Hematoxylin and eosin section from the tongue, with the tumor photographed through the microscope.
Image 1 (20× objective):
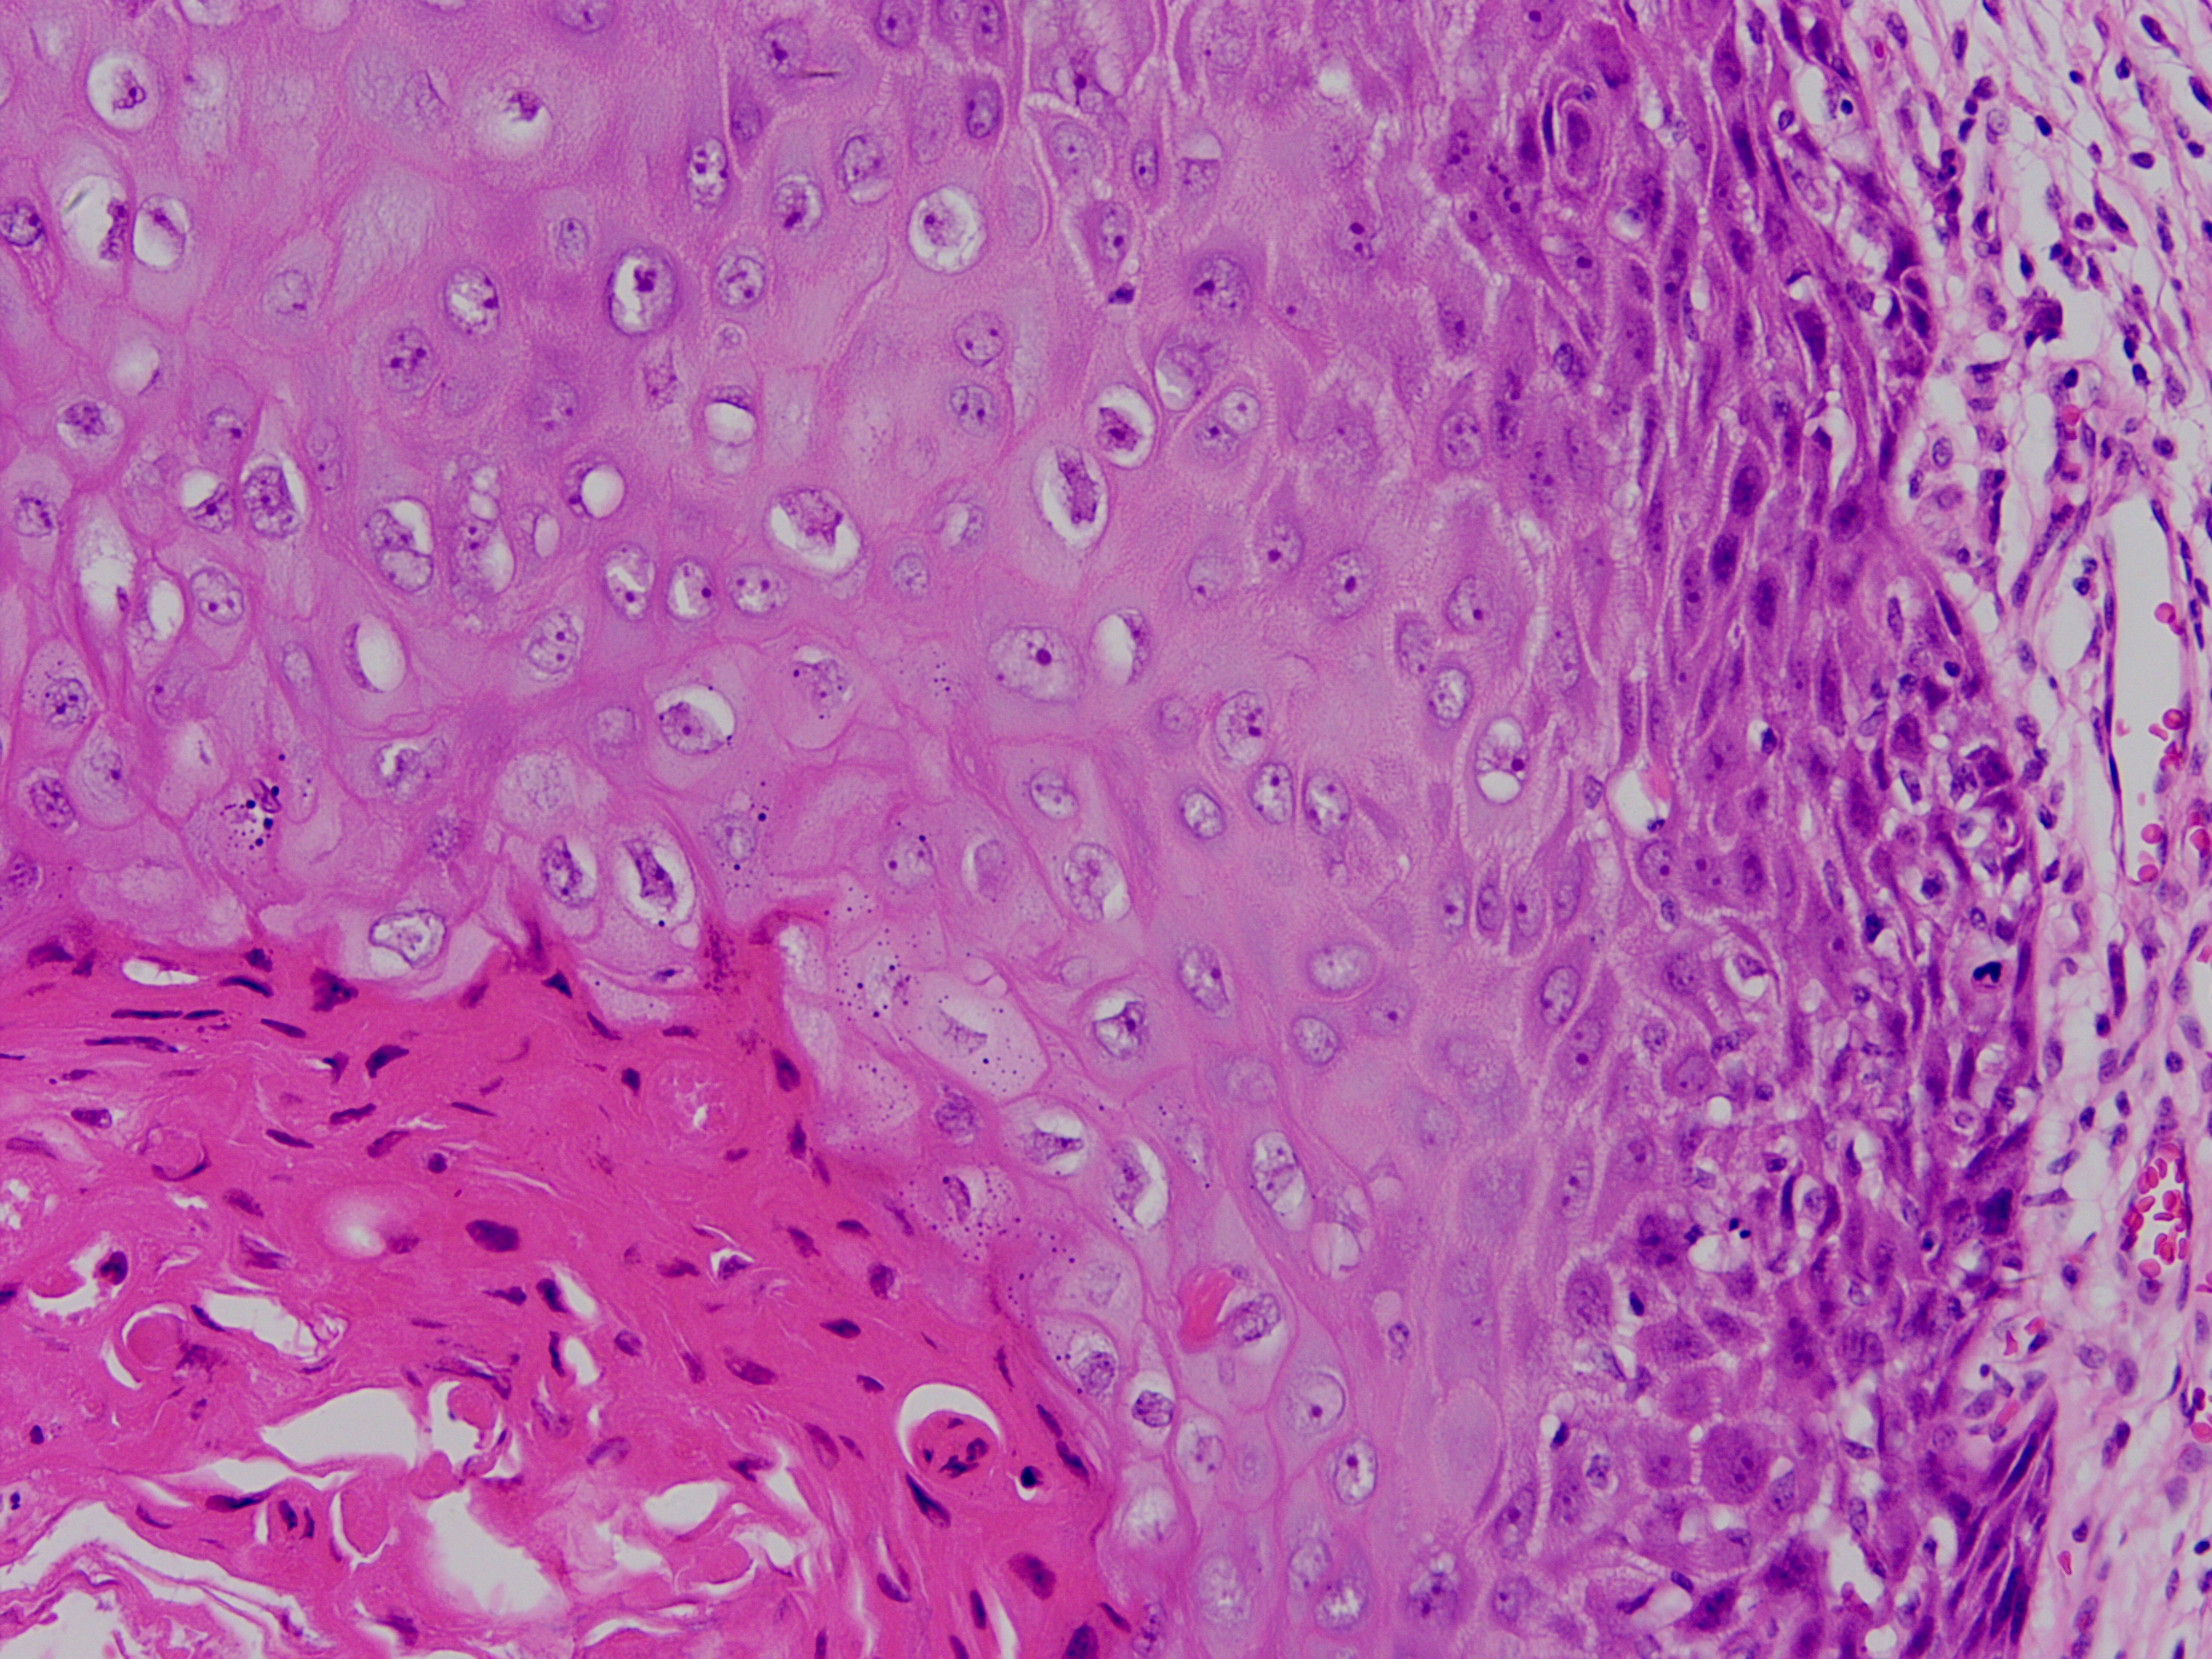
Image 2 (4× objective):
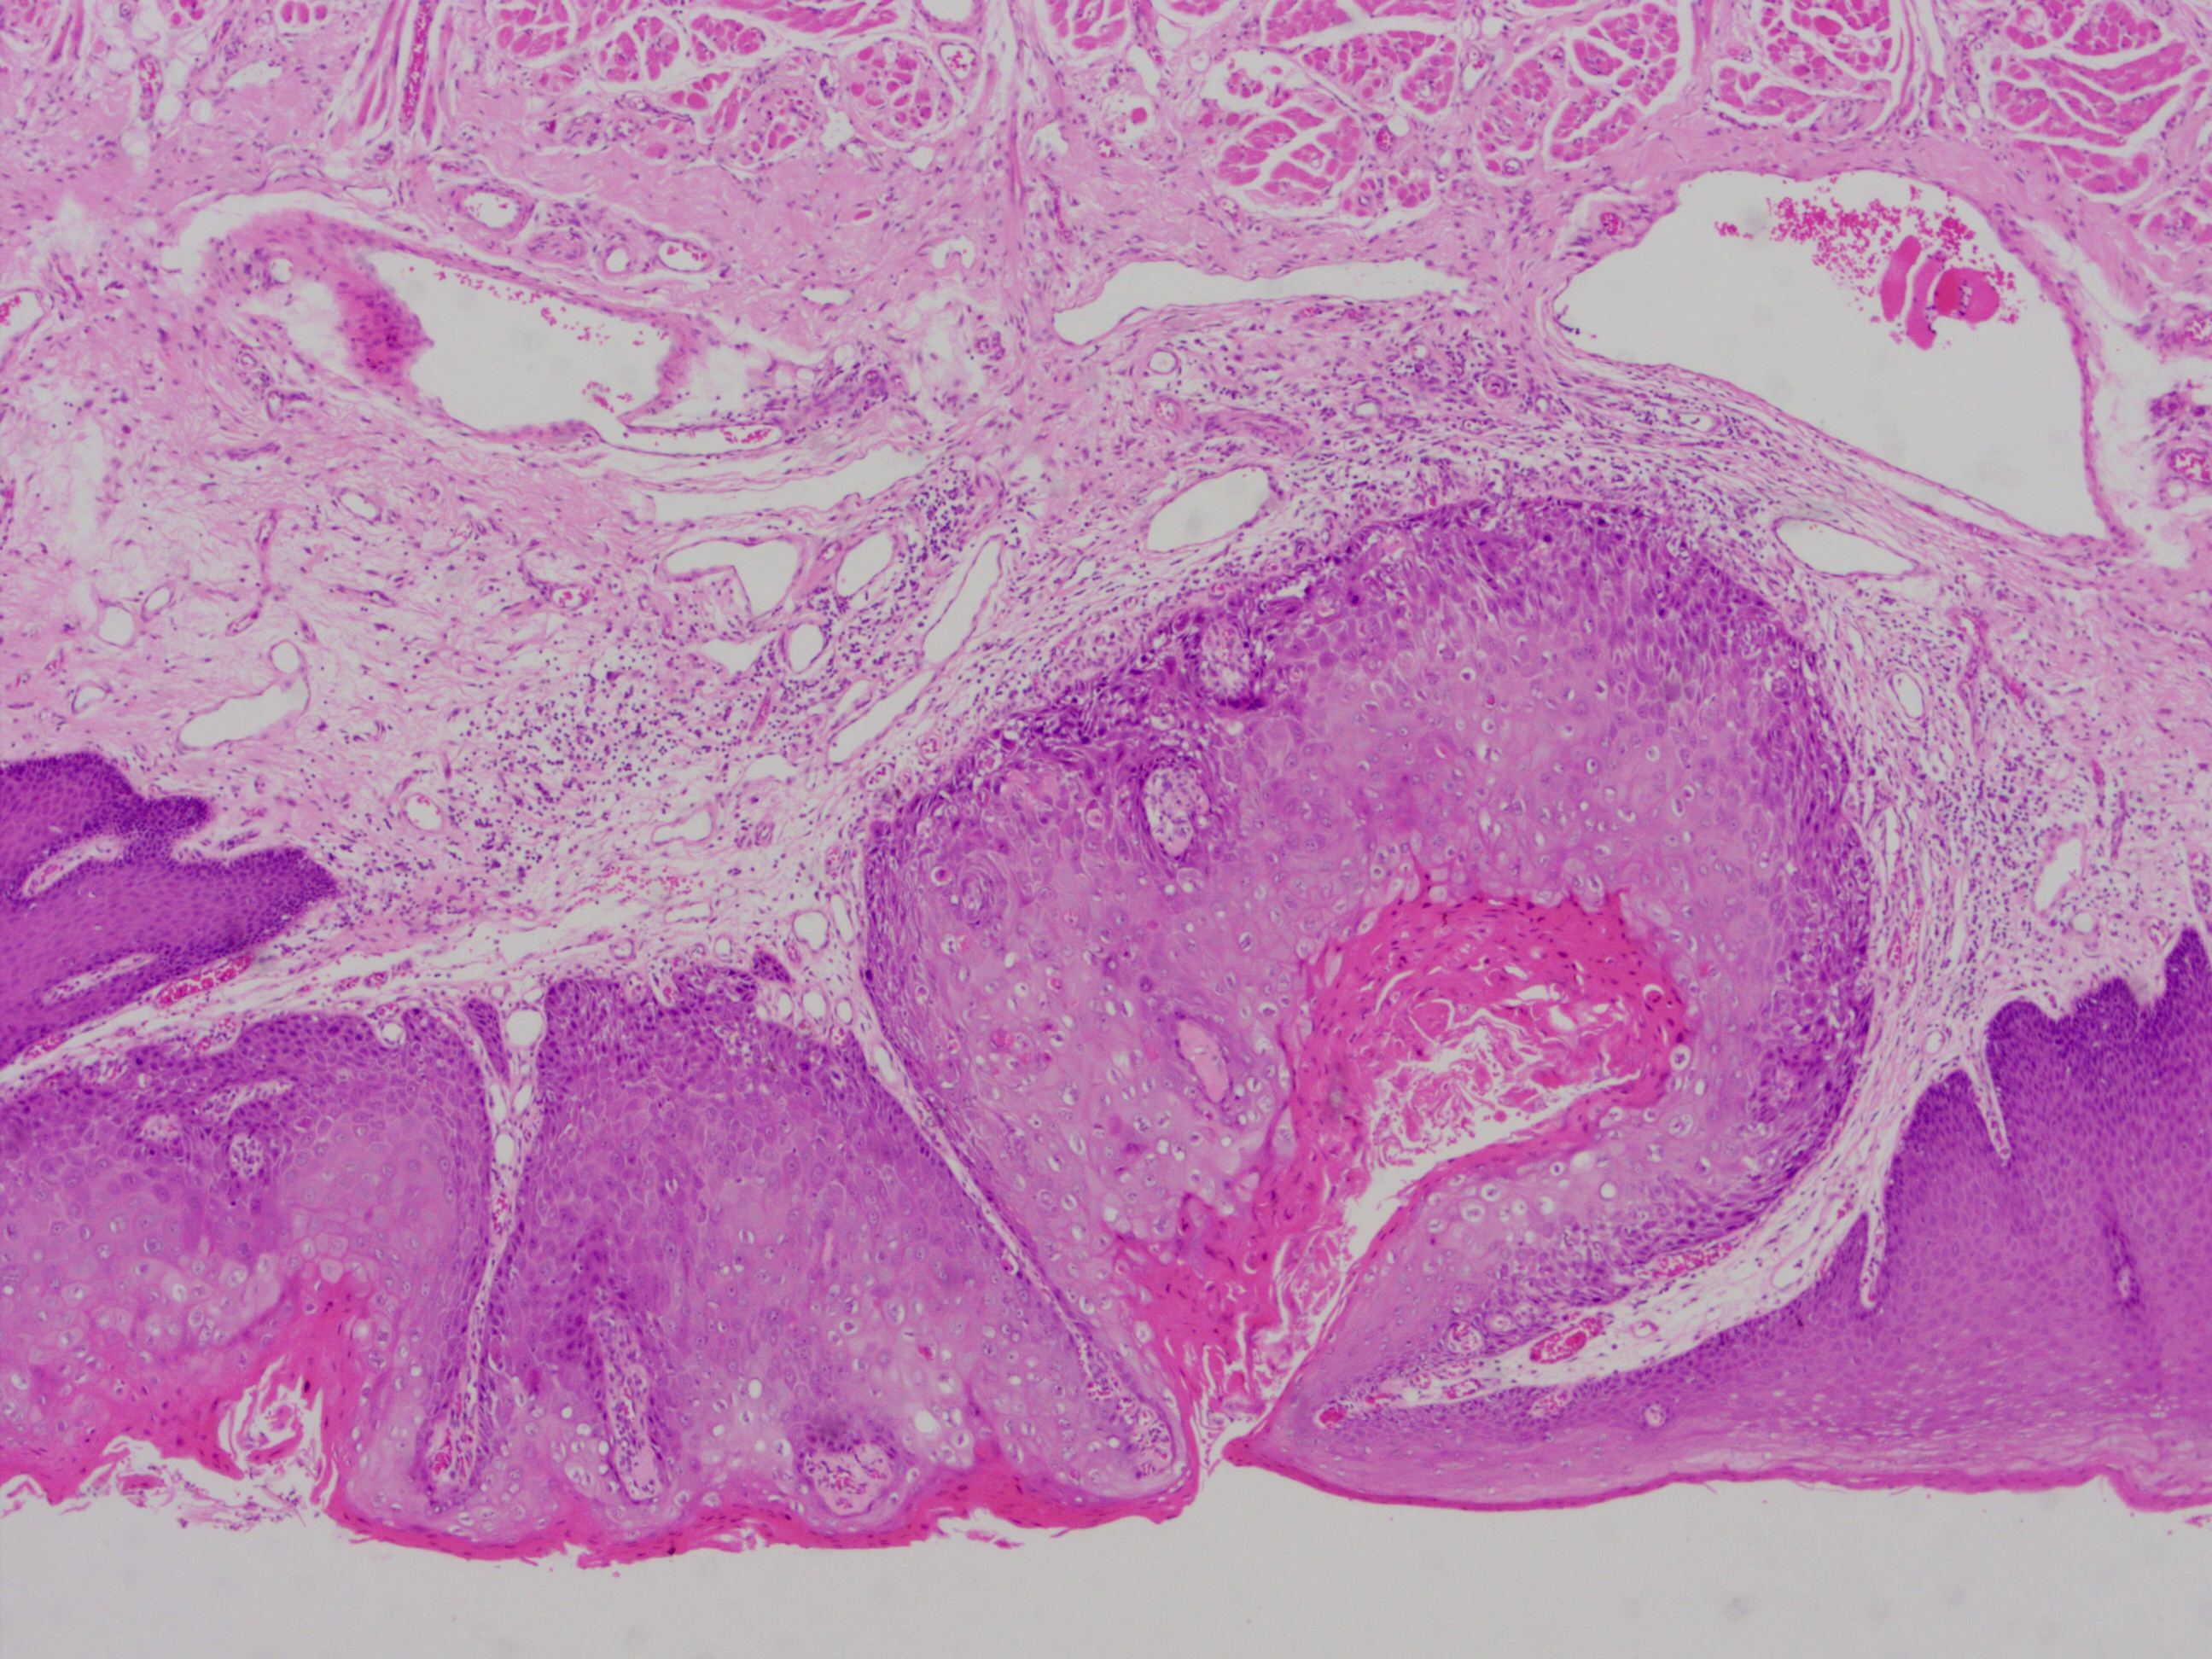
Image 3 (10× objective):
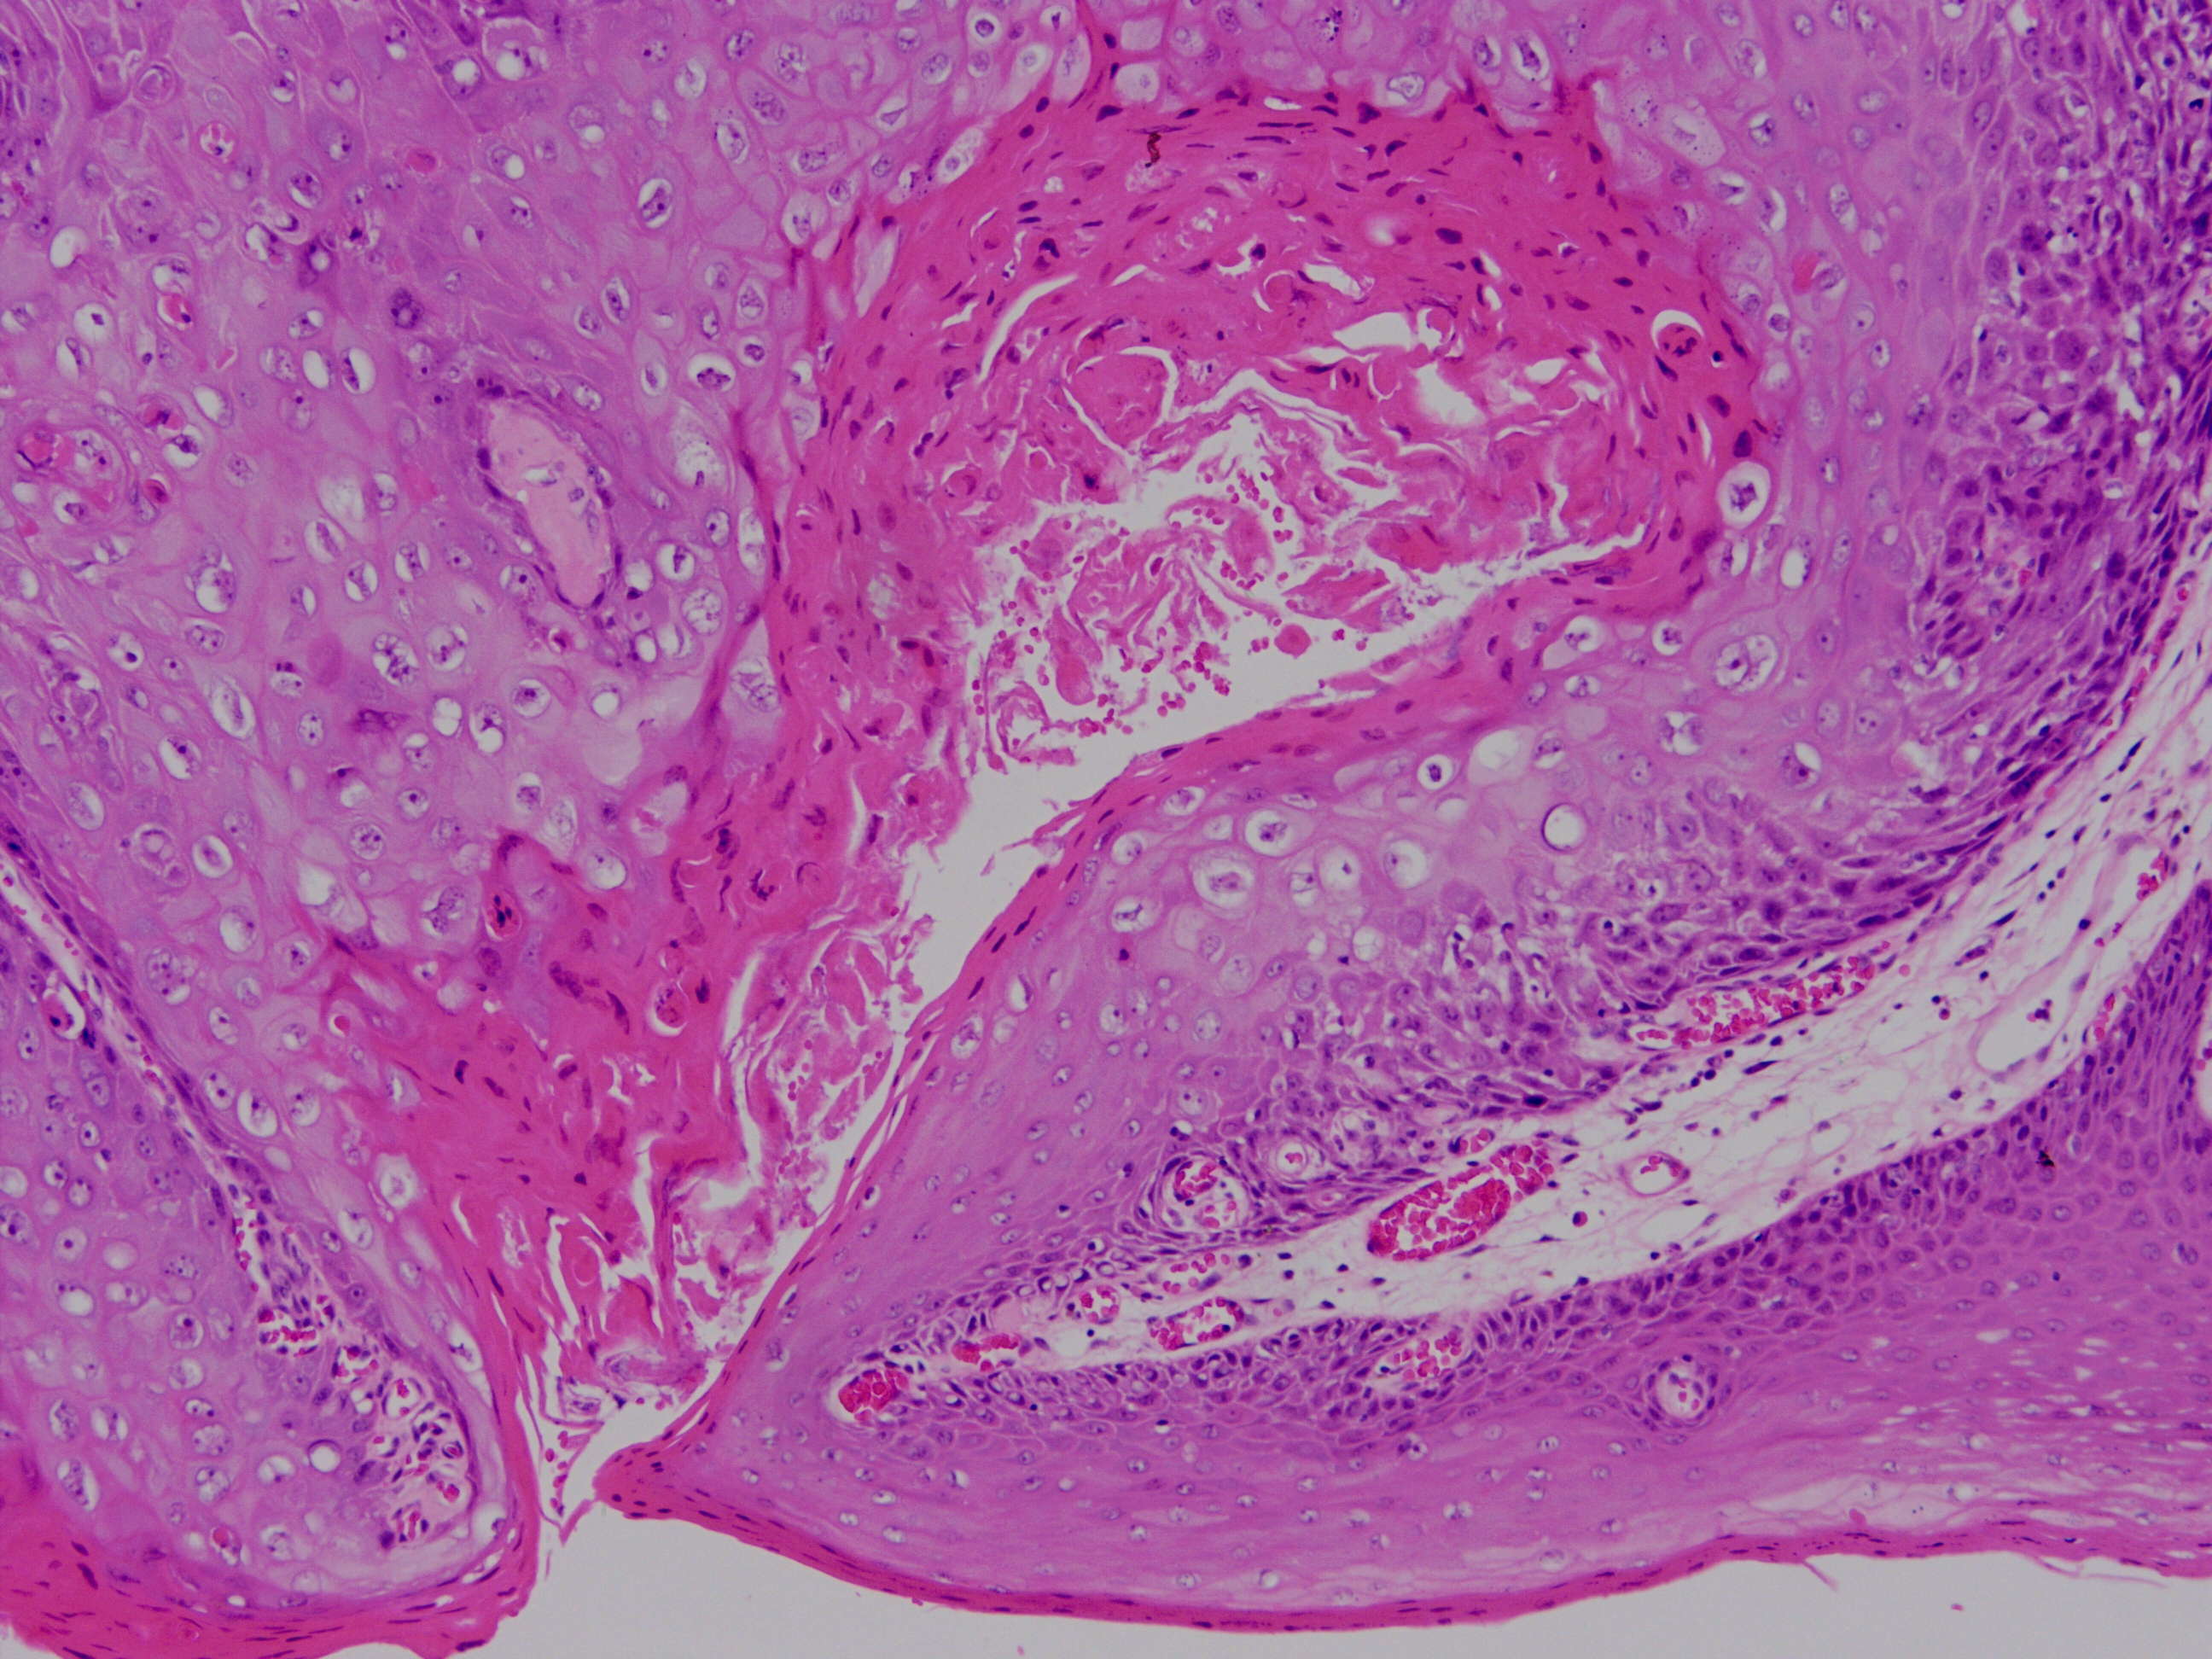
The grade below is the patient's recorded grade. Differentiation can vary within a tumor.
{
  "diagnosis": "oral squamous cell carcinoma",
  "differentiation": "well differentiated"
}